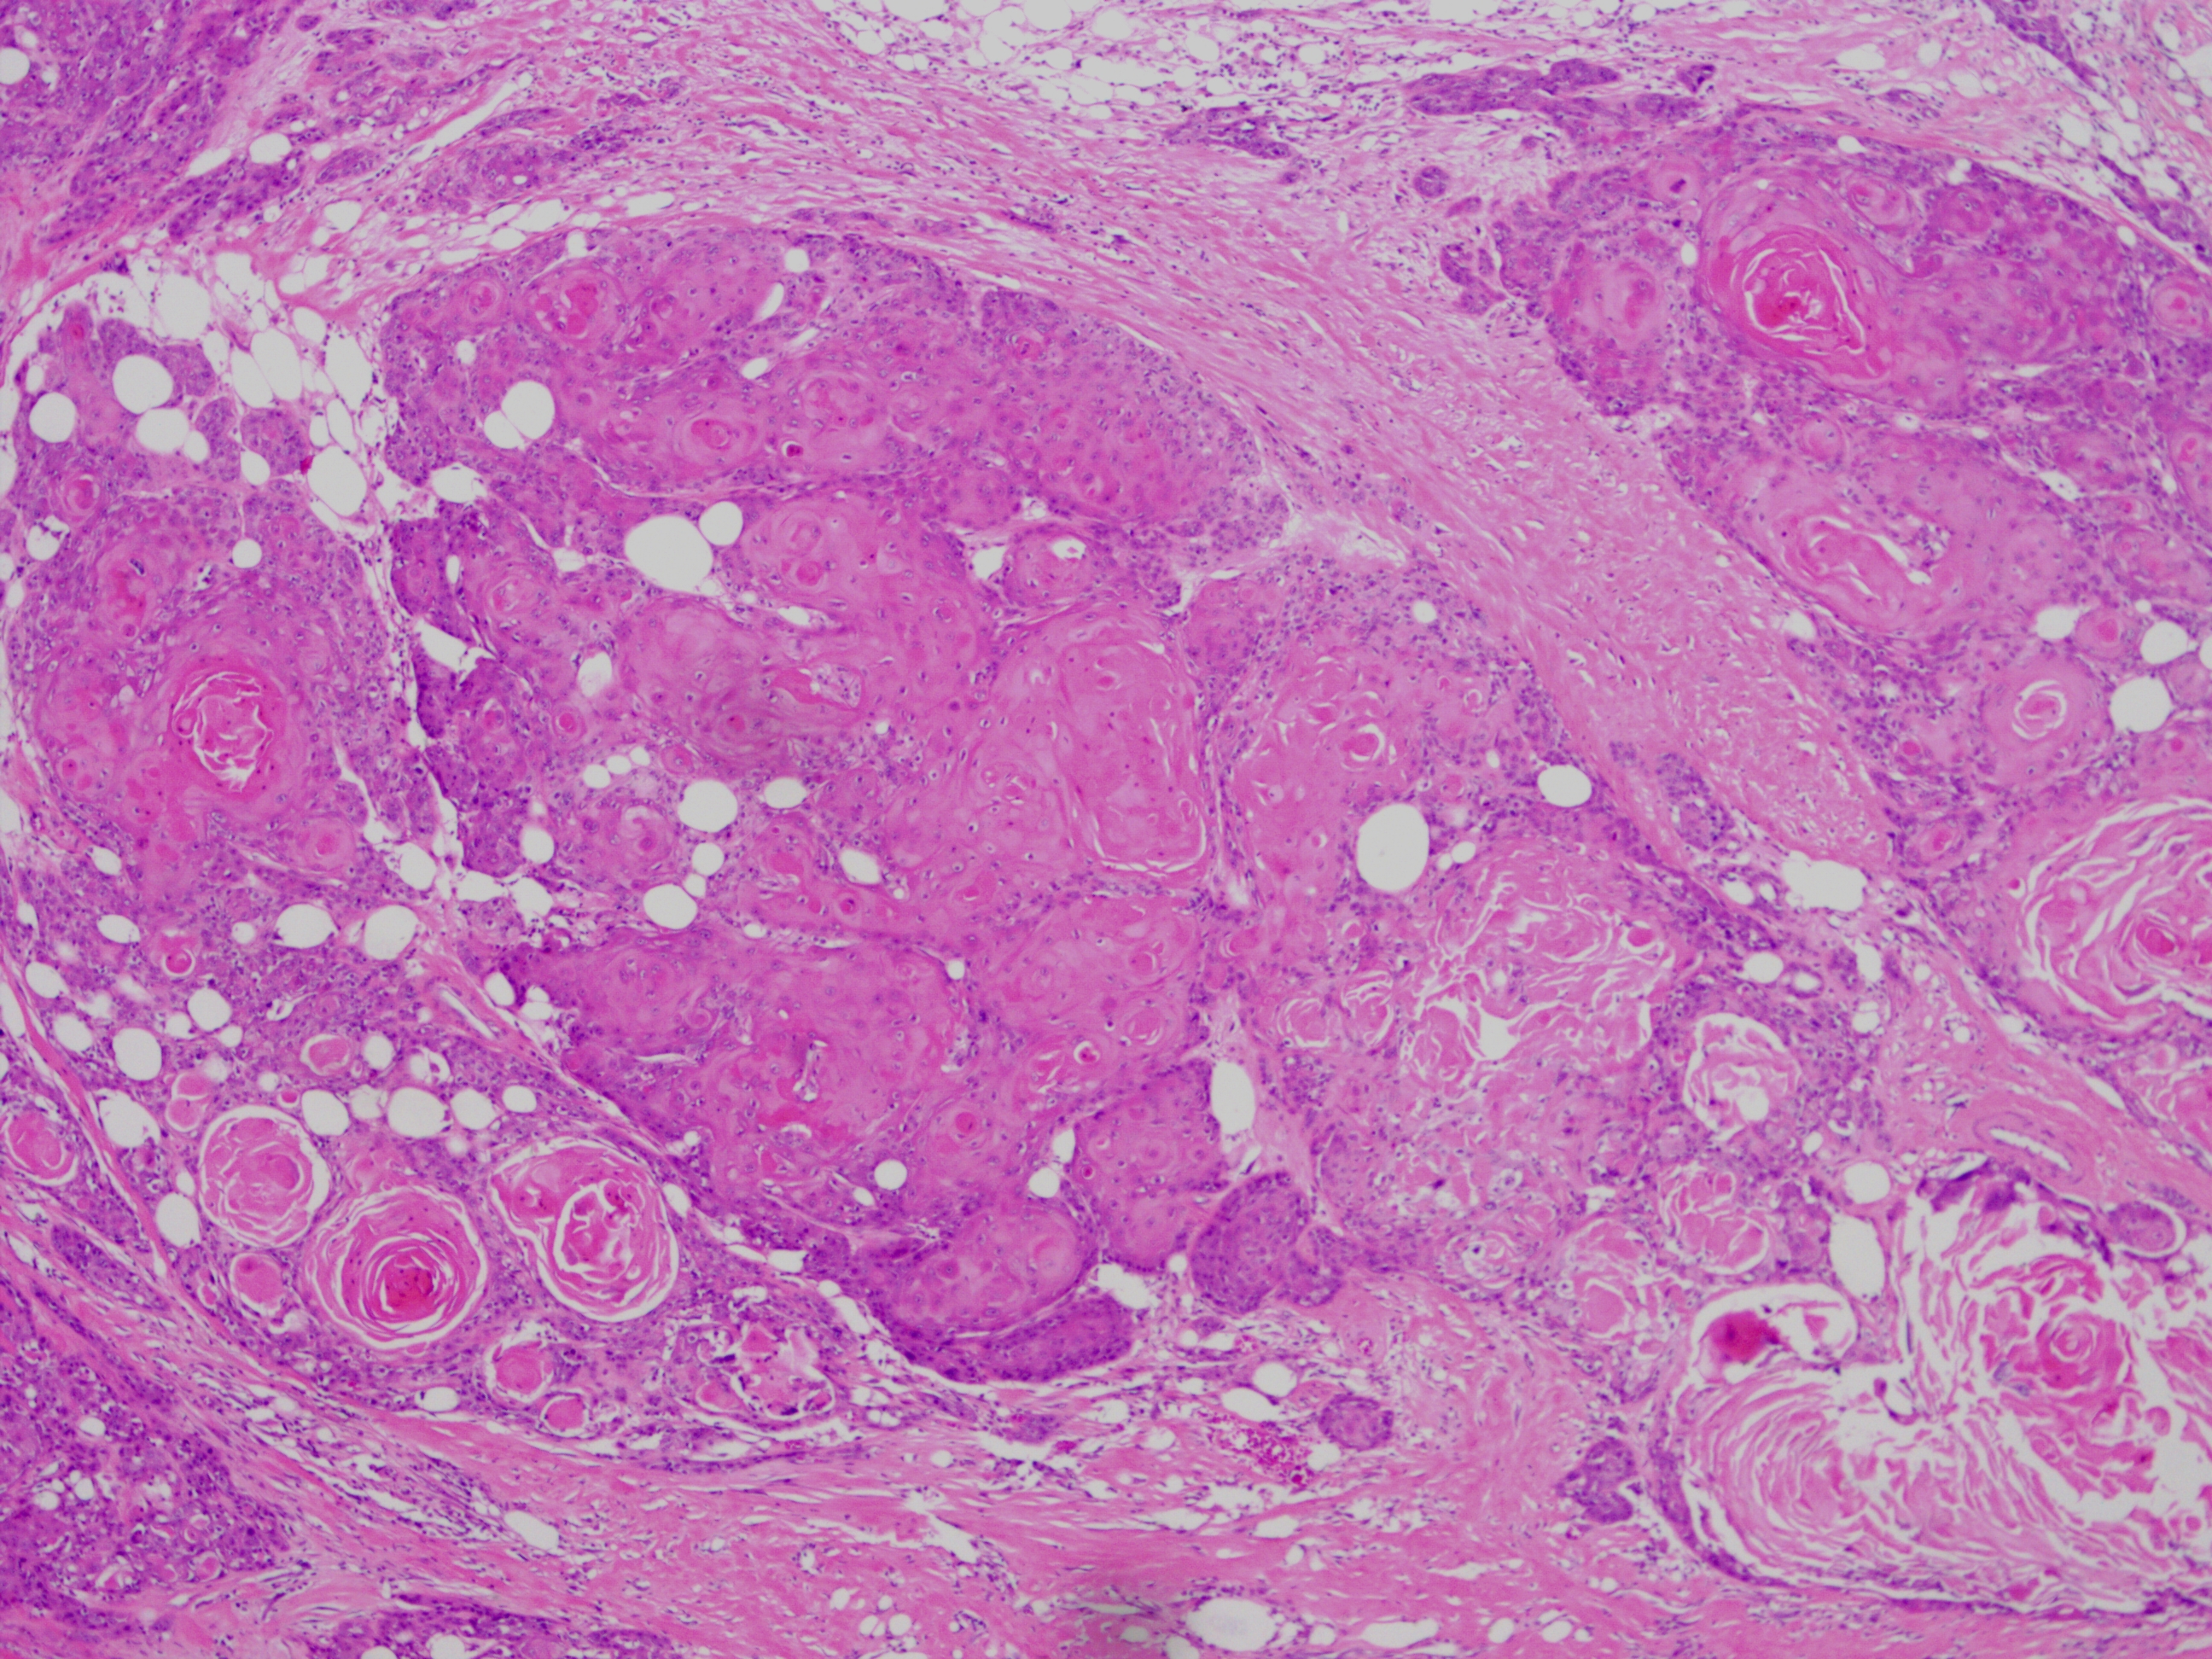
(H&E, total magnification 40×)
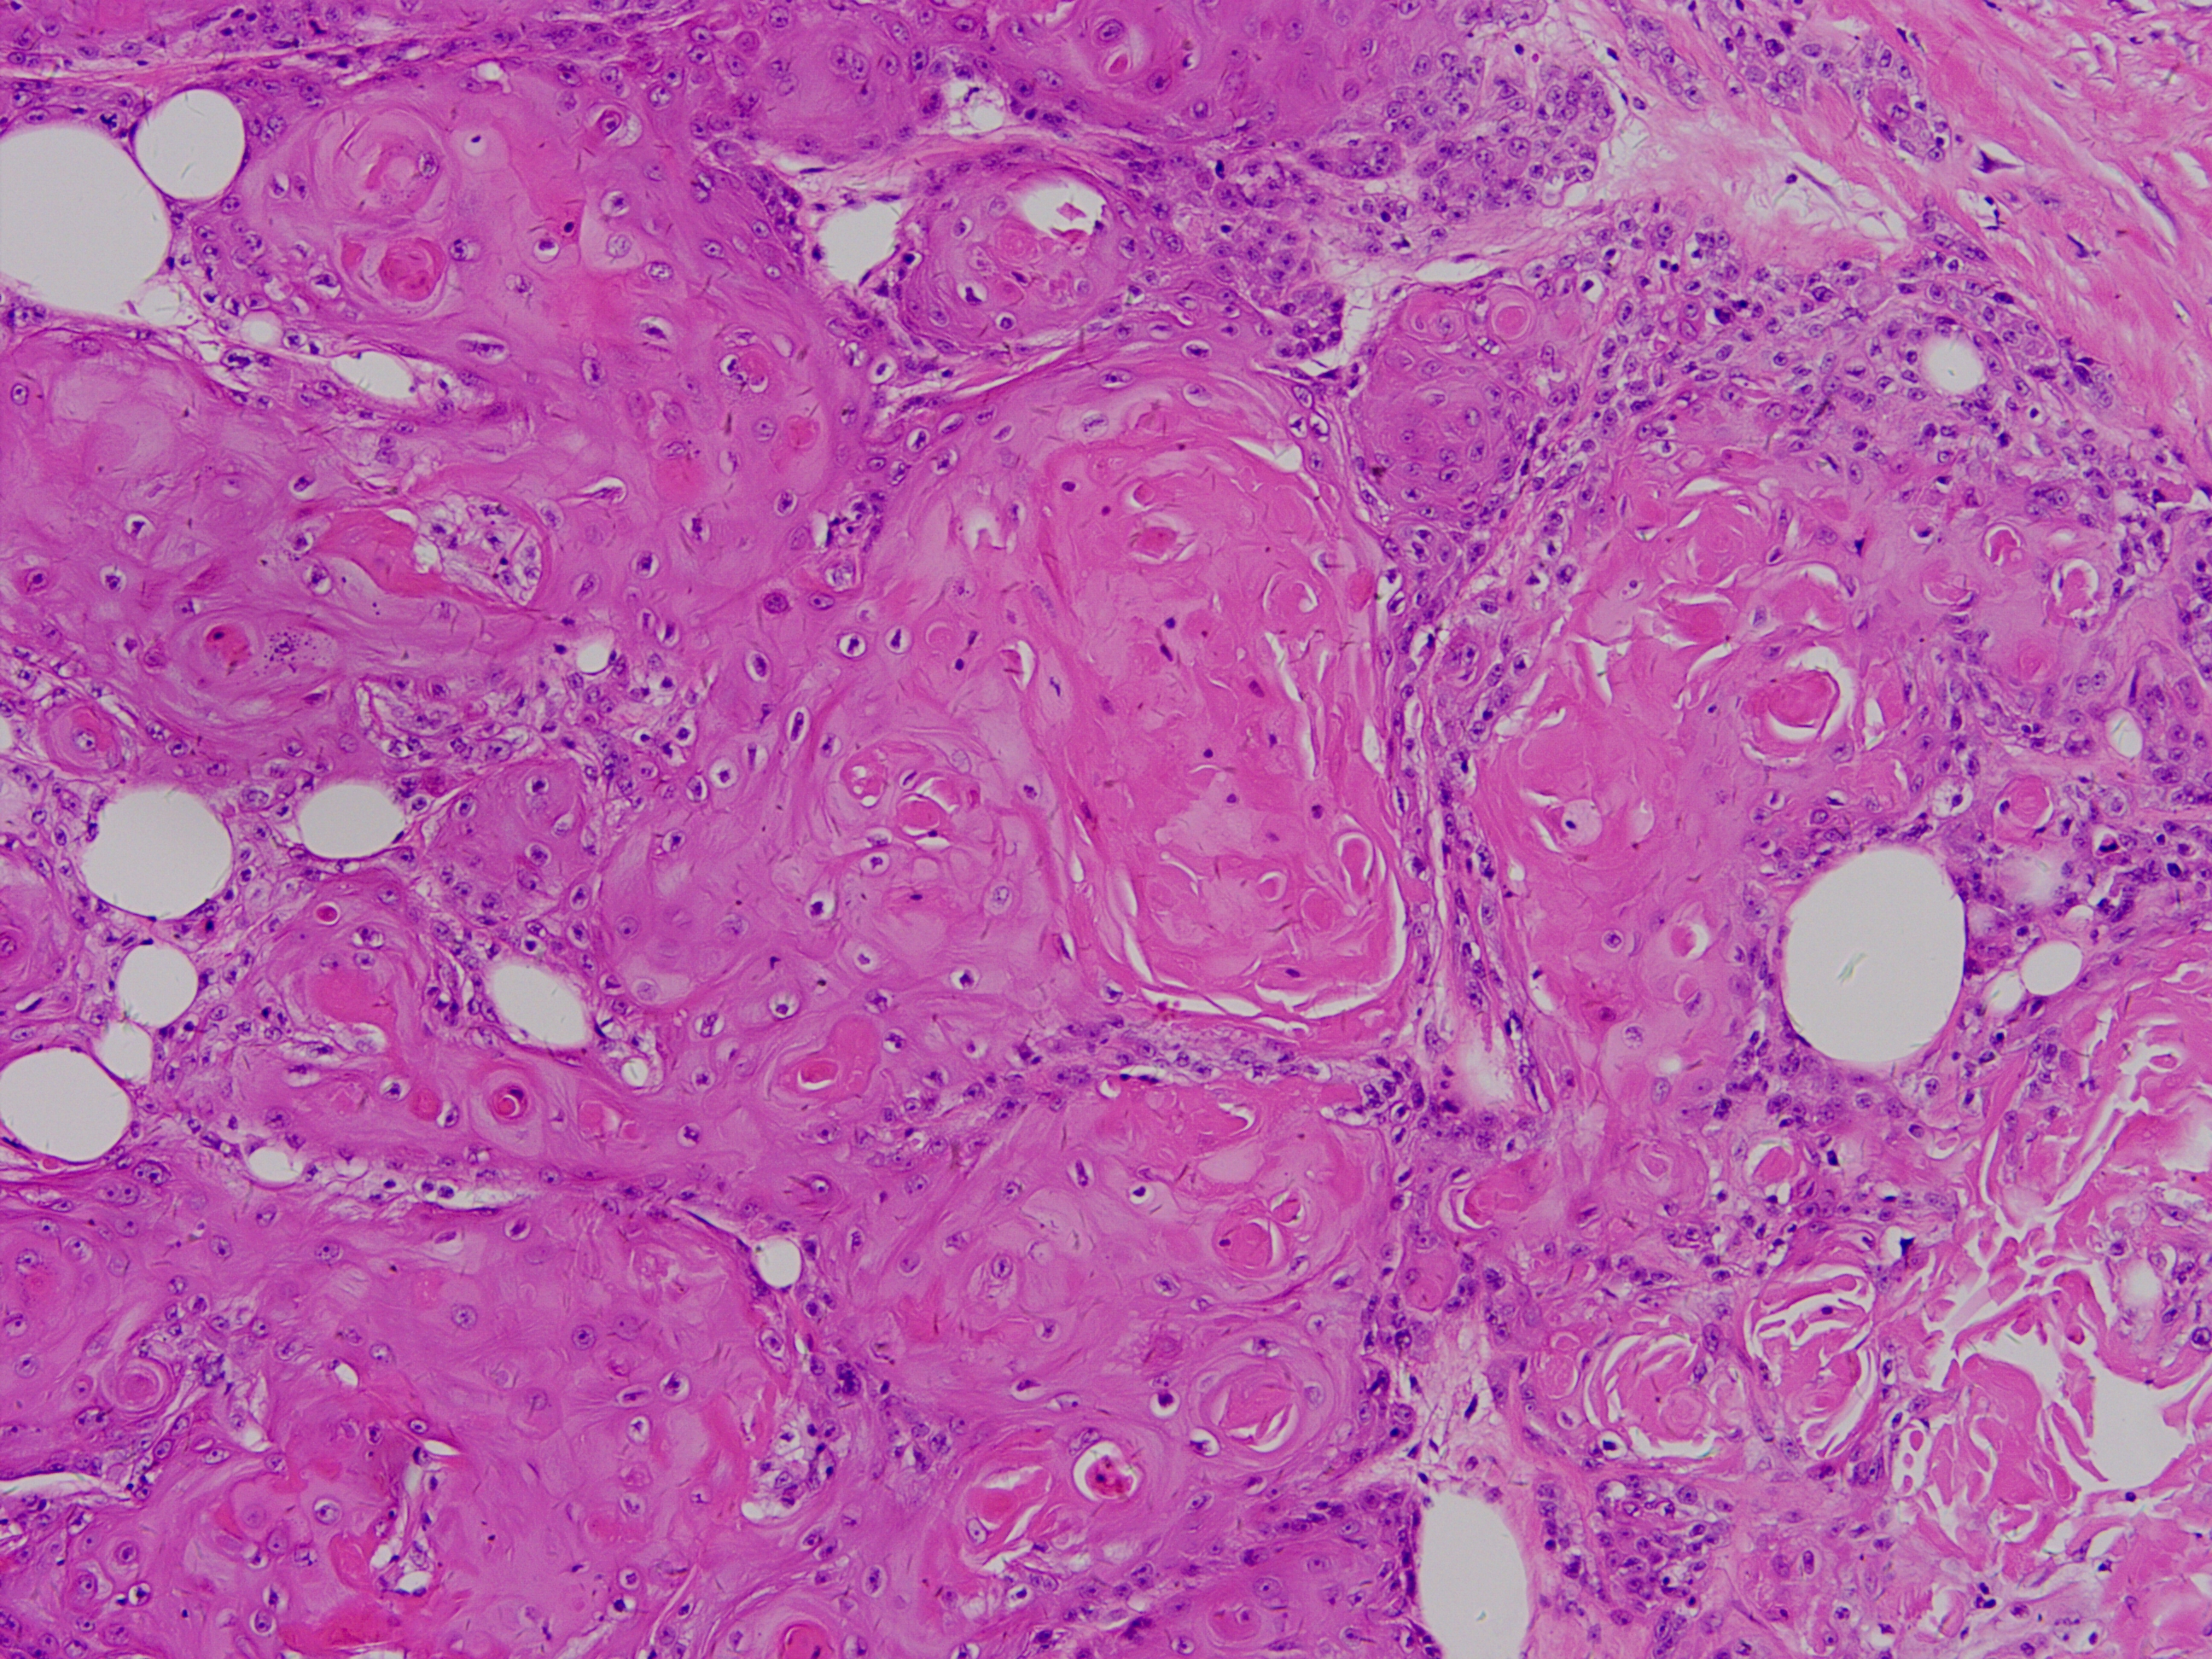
(H&E, total magnification 100×)
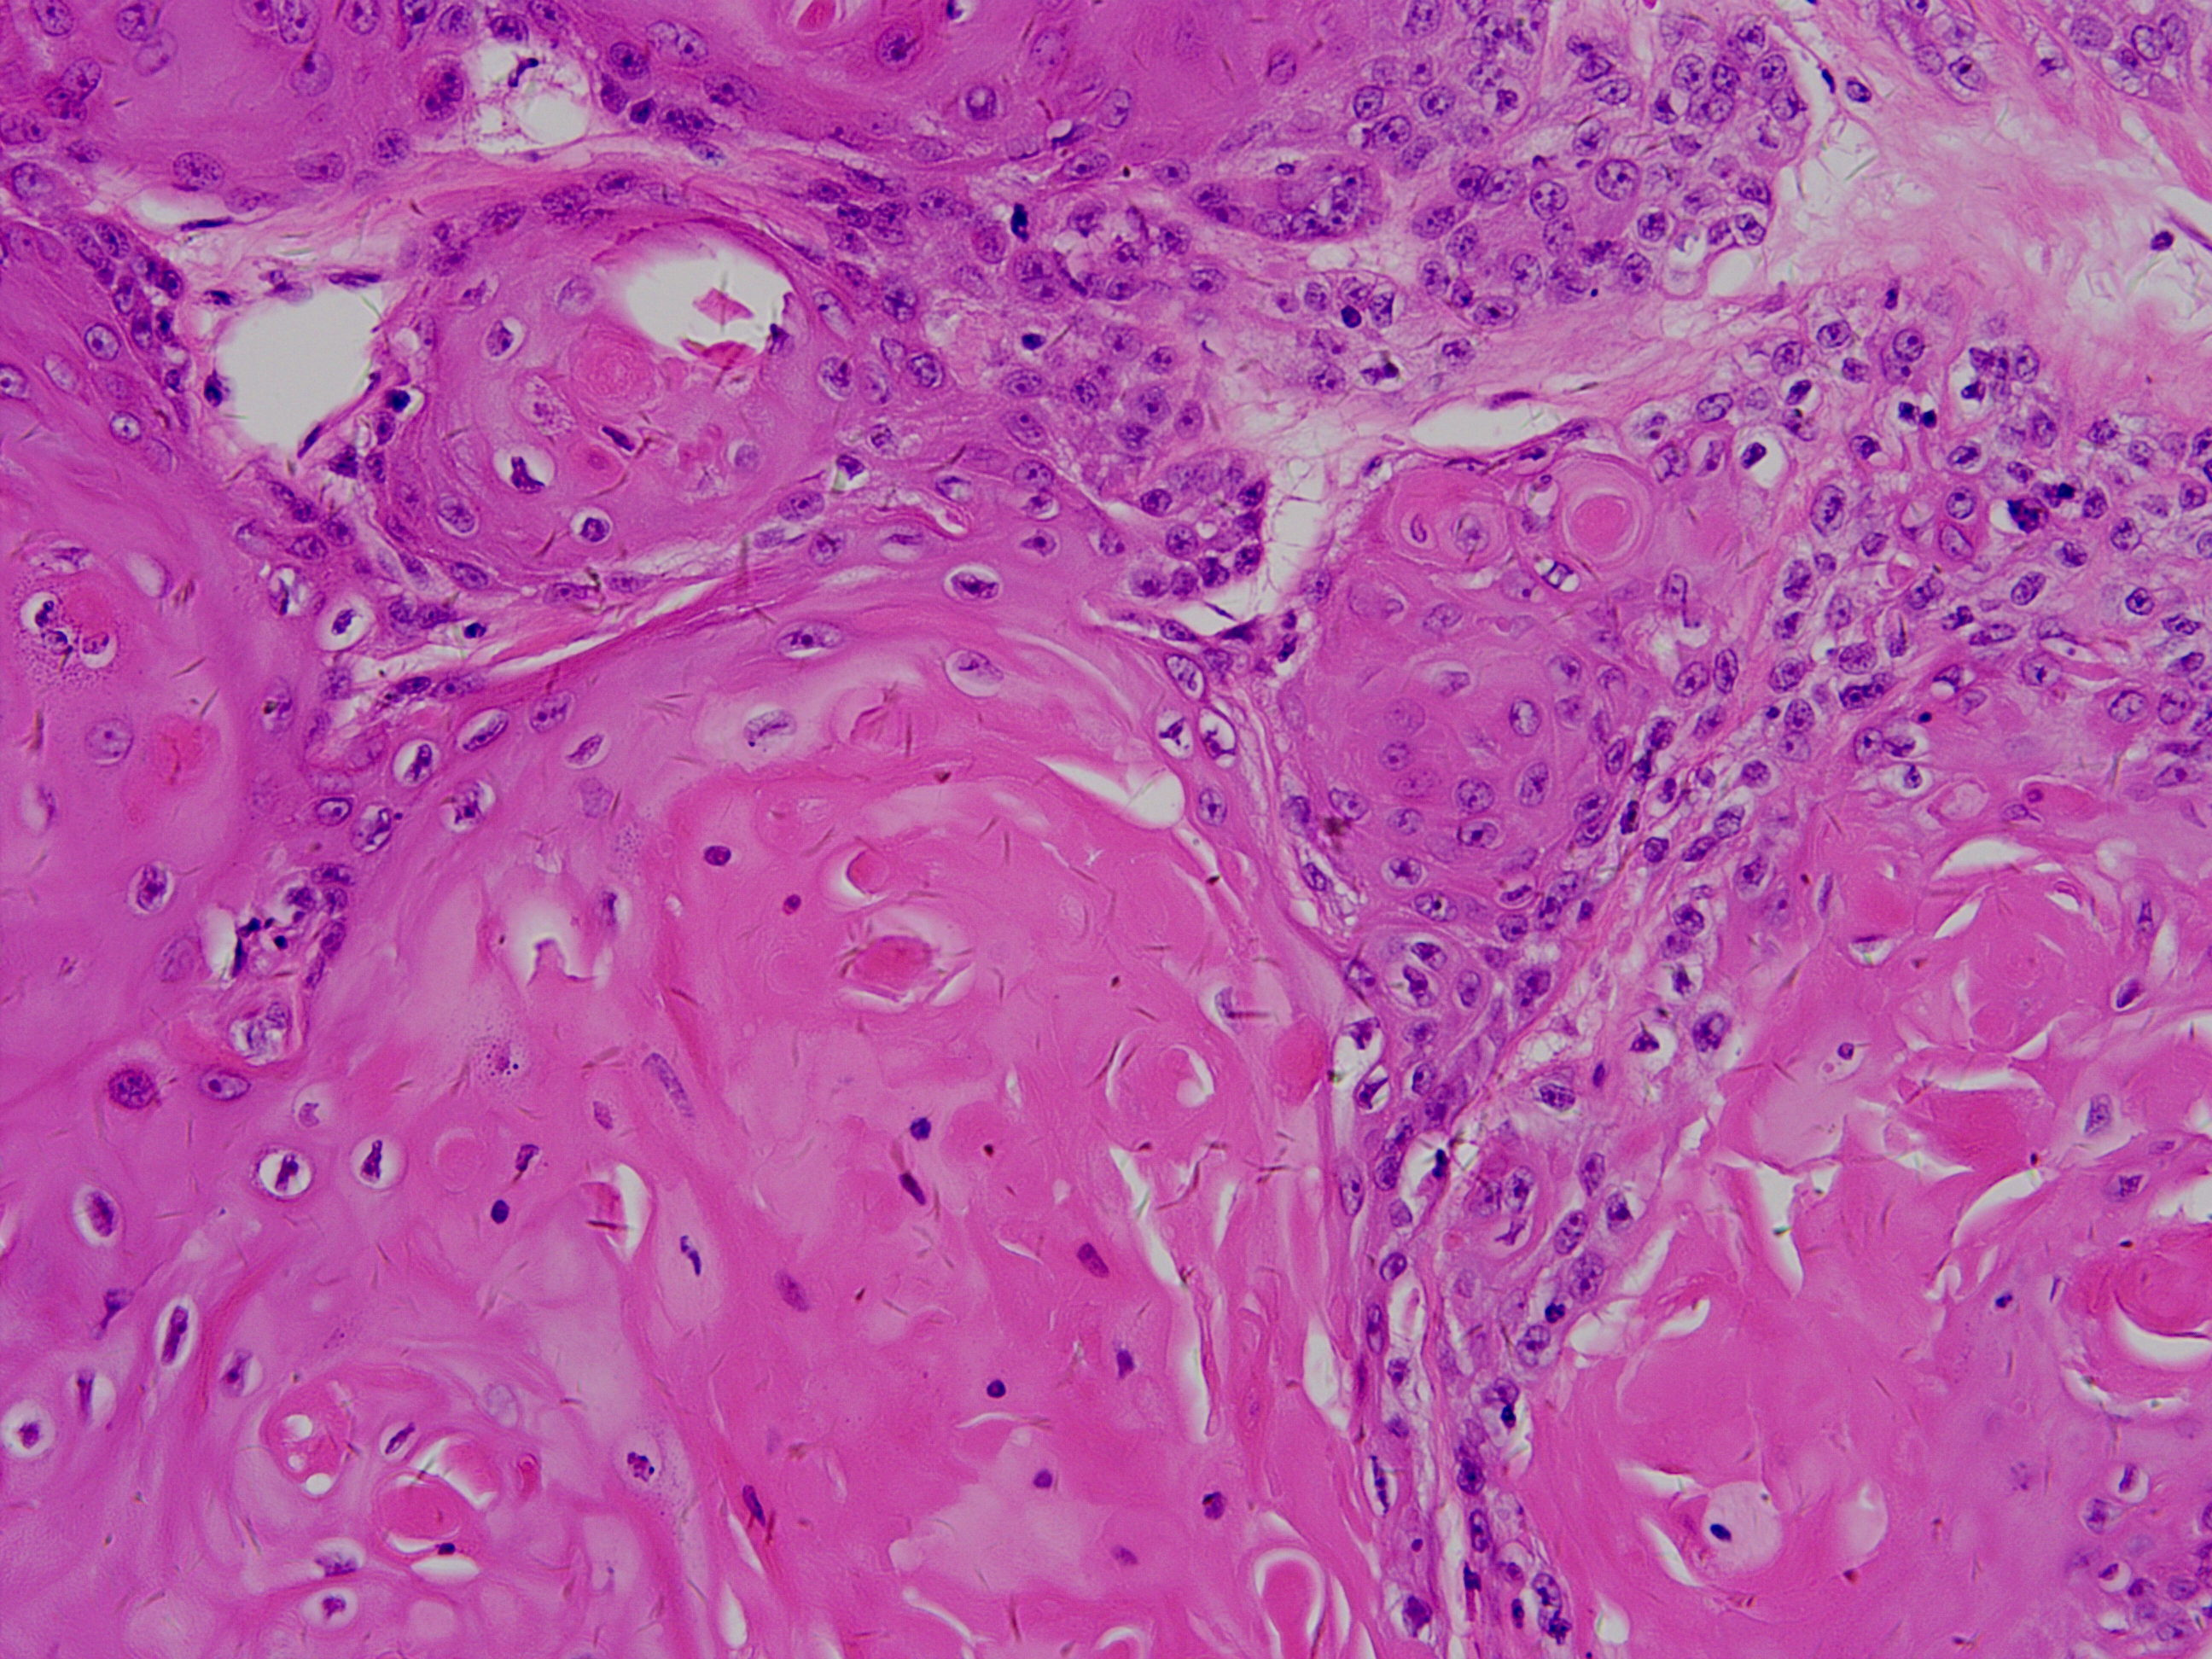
(H&E, total magnification 200×)
Light microscopy, hematoxylin and eosin stain, tissue from the gingiva or jaw. In view is the core of the tumor.
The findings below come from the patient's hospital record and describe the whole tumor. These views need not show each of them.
Diagnosis: oral squamous cell carcinoma
Tumor differentiation: moderately differentiated
Vascular invasion: not recorded
Perineural invasion (PNI): not recorded
Regional lymph node metastasis: not recorded
Surgical margin: negative